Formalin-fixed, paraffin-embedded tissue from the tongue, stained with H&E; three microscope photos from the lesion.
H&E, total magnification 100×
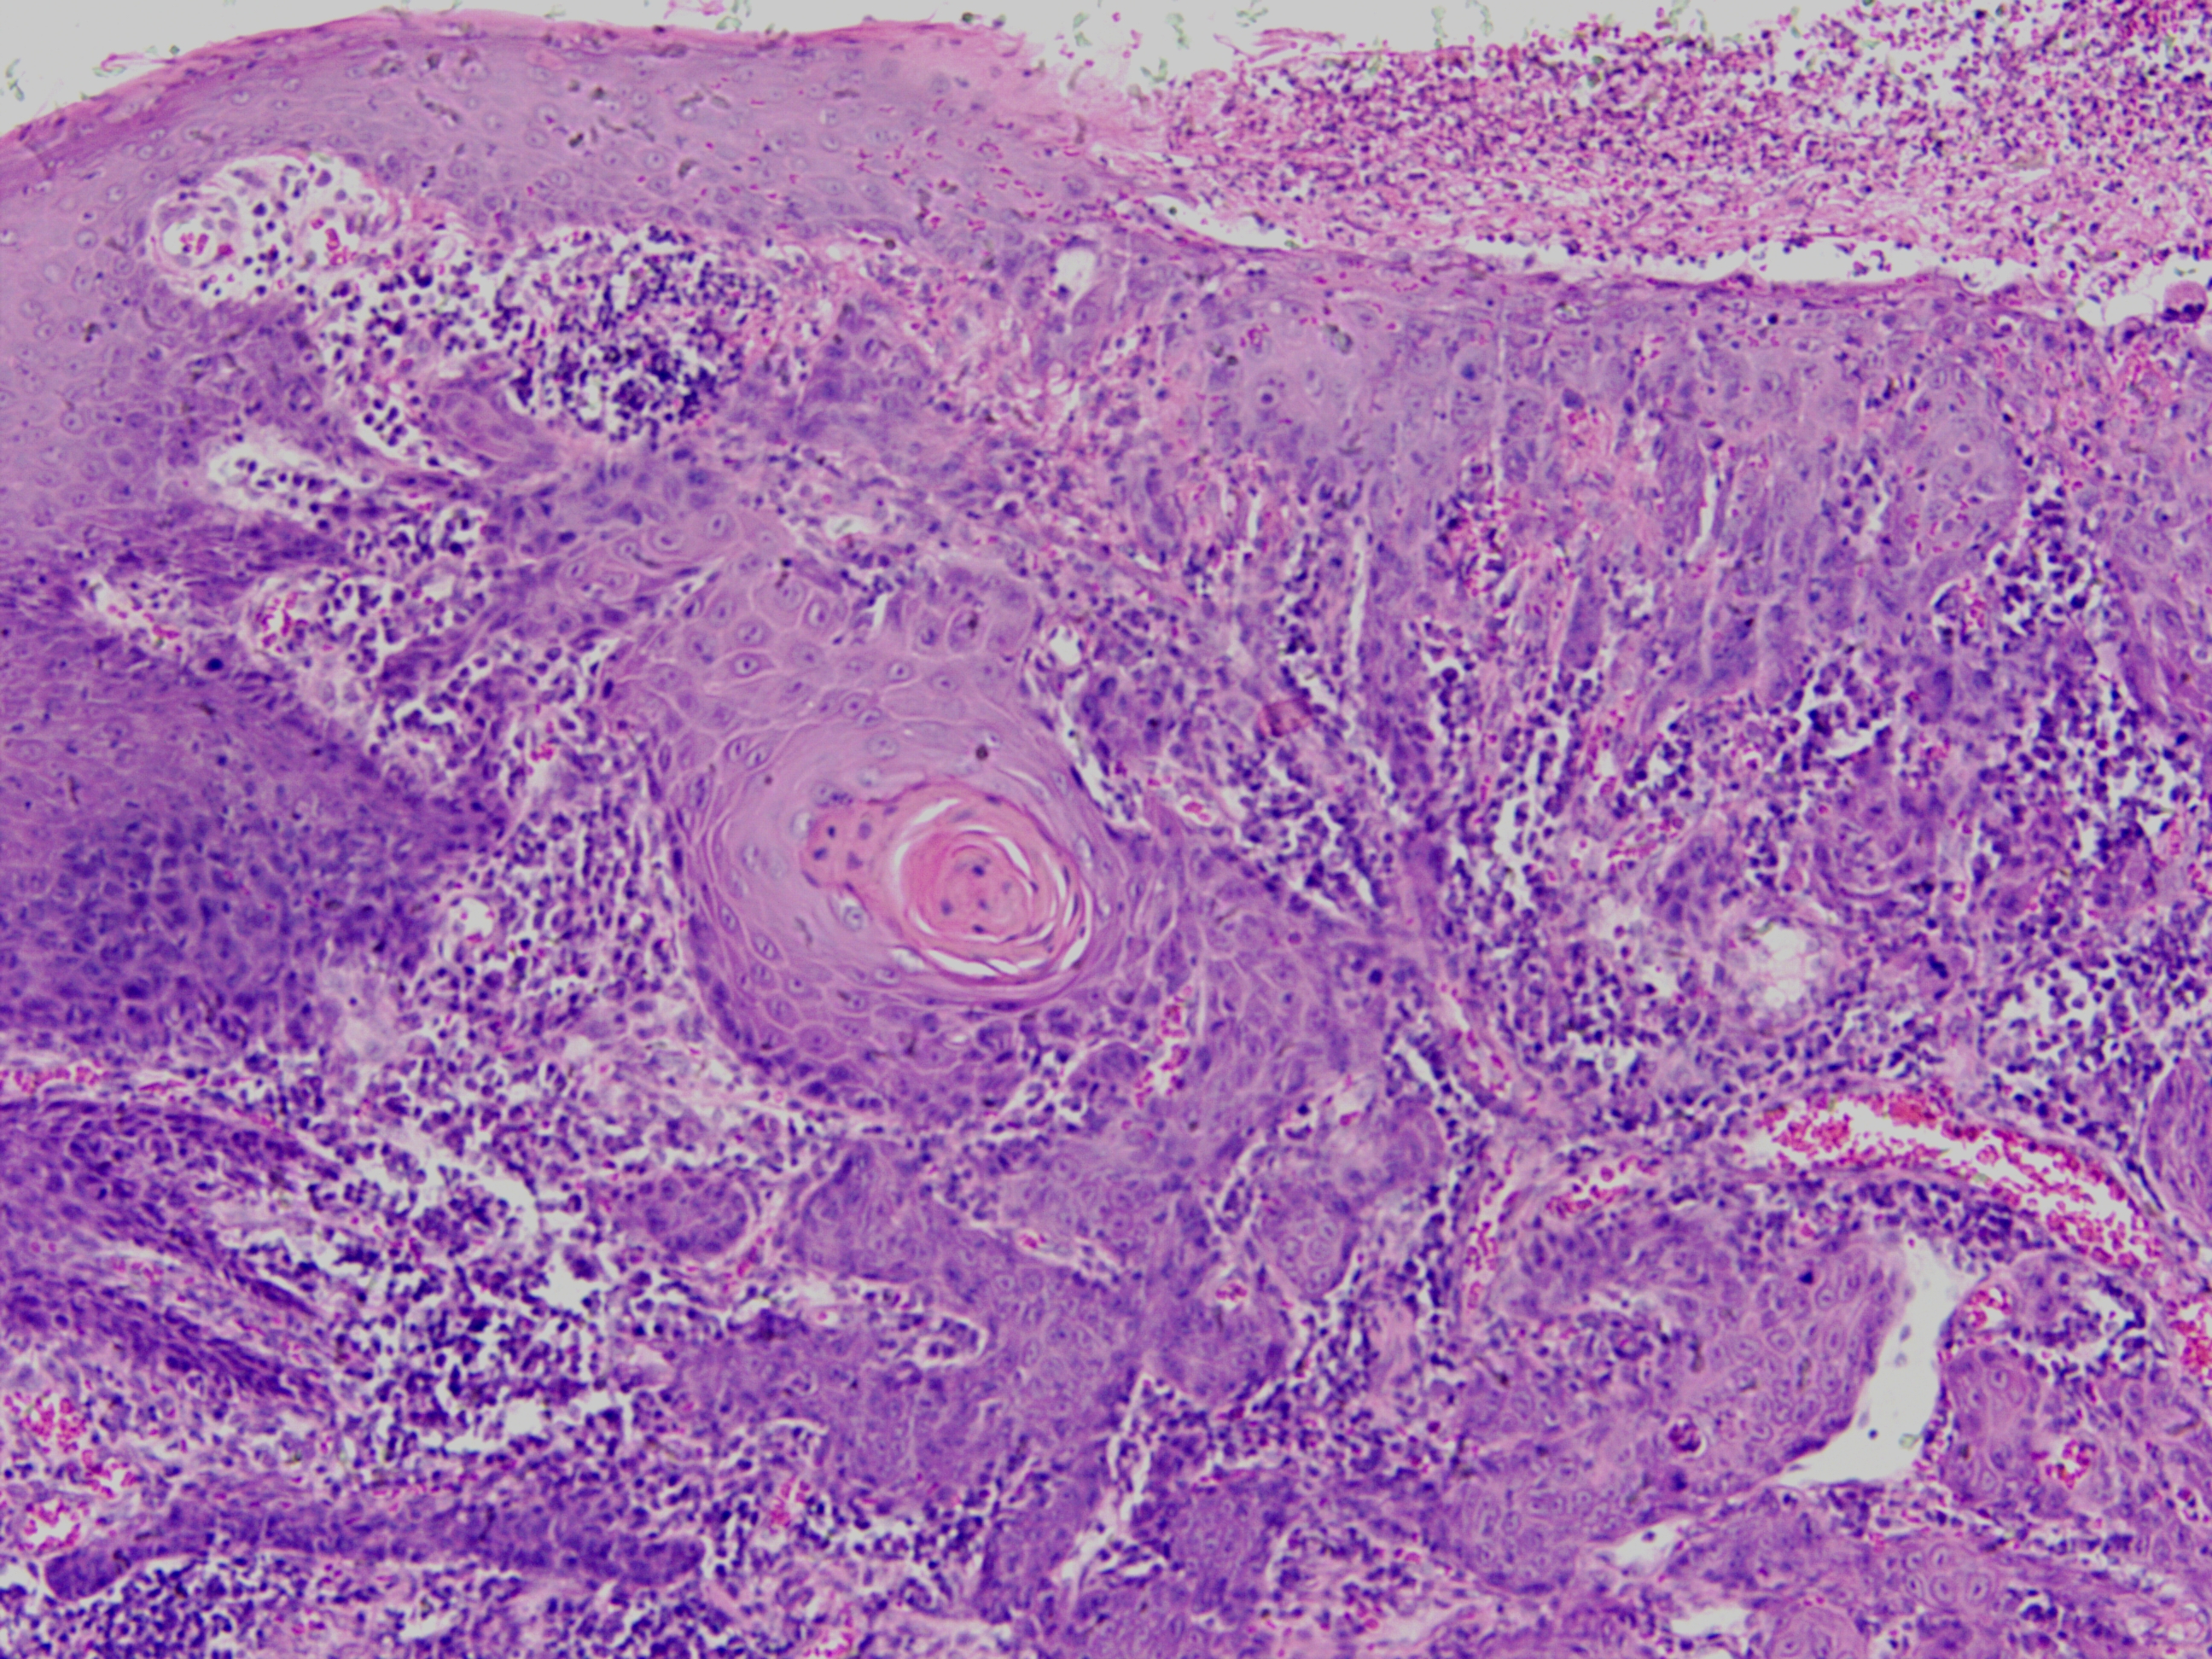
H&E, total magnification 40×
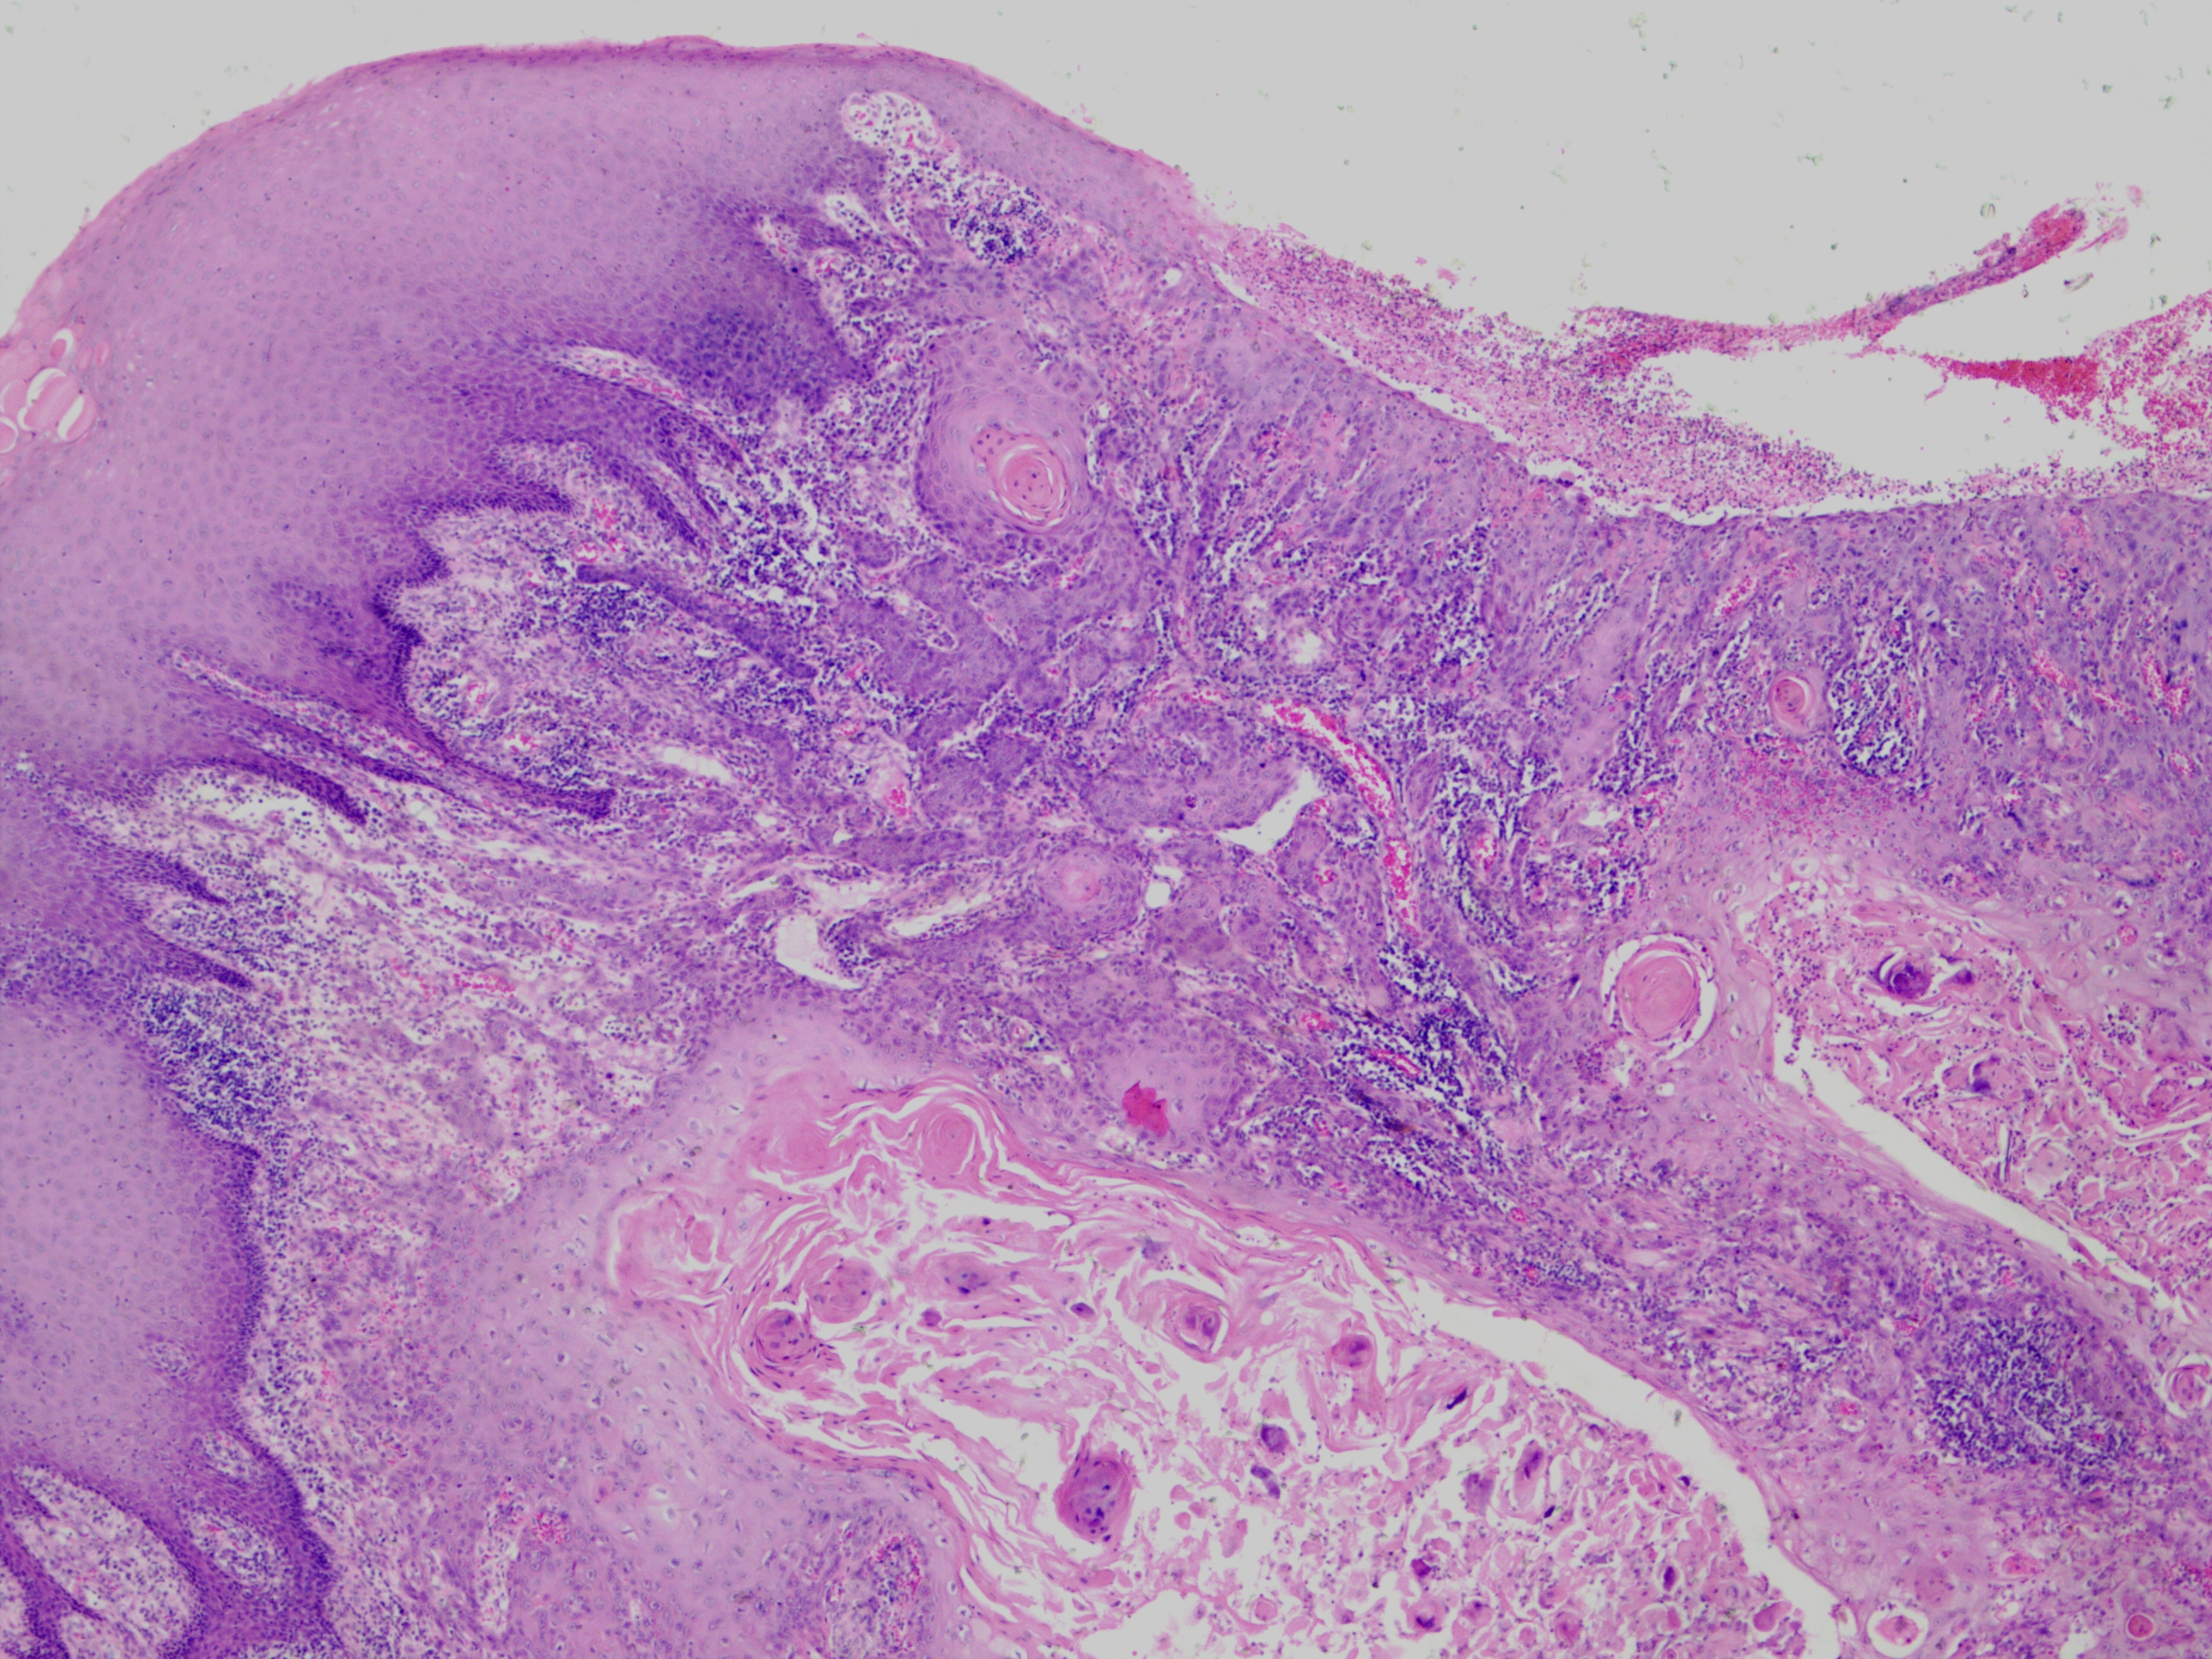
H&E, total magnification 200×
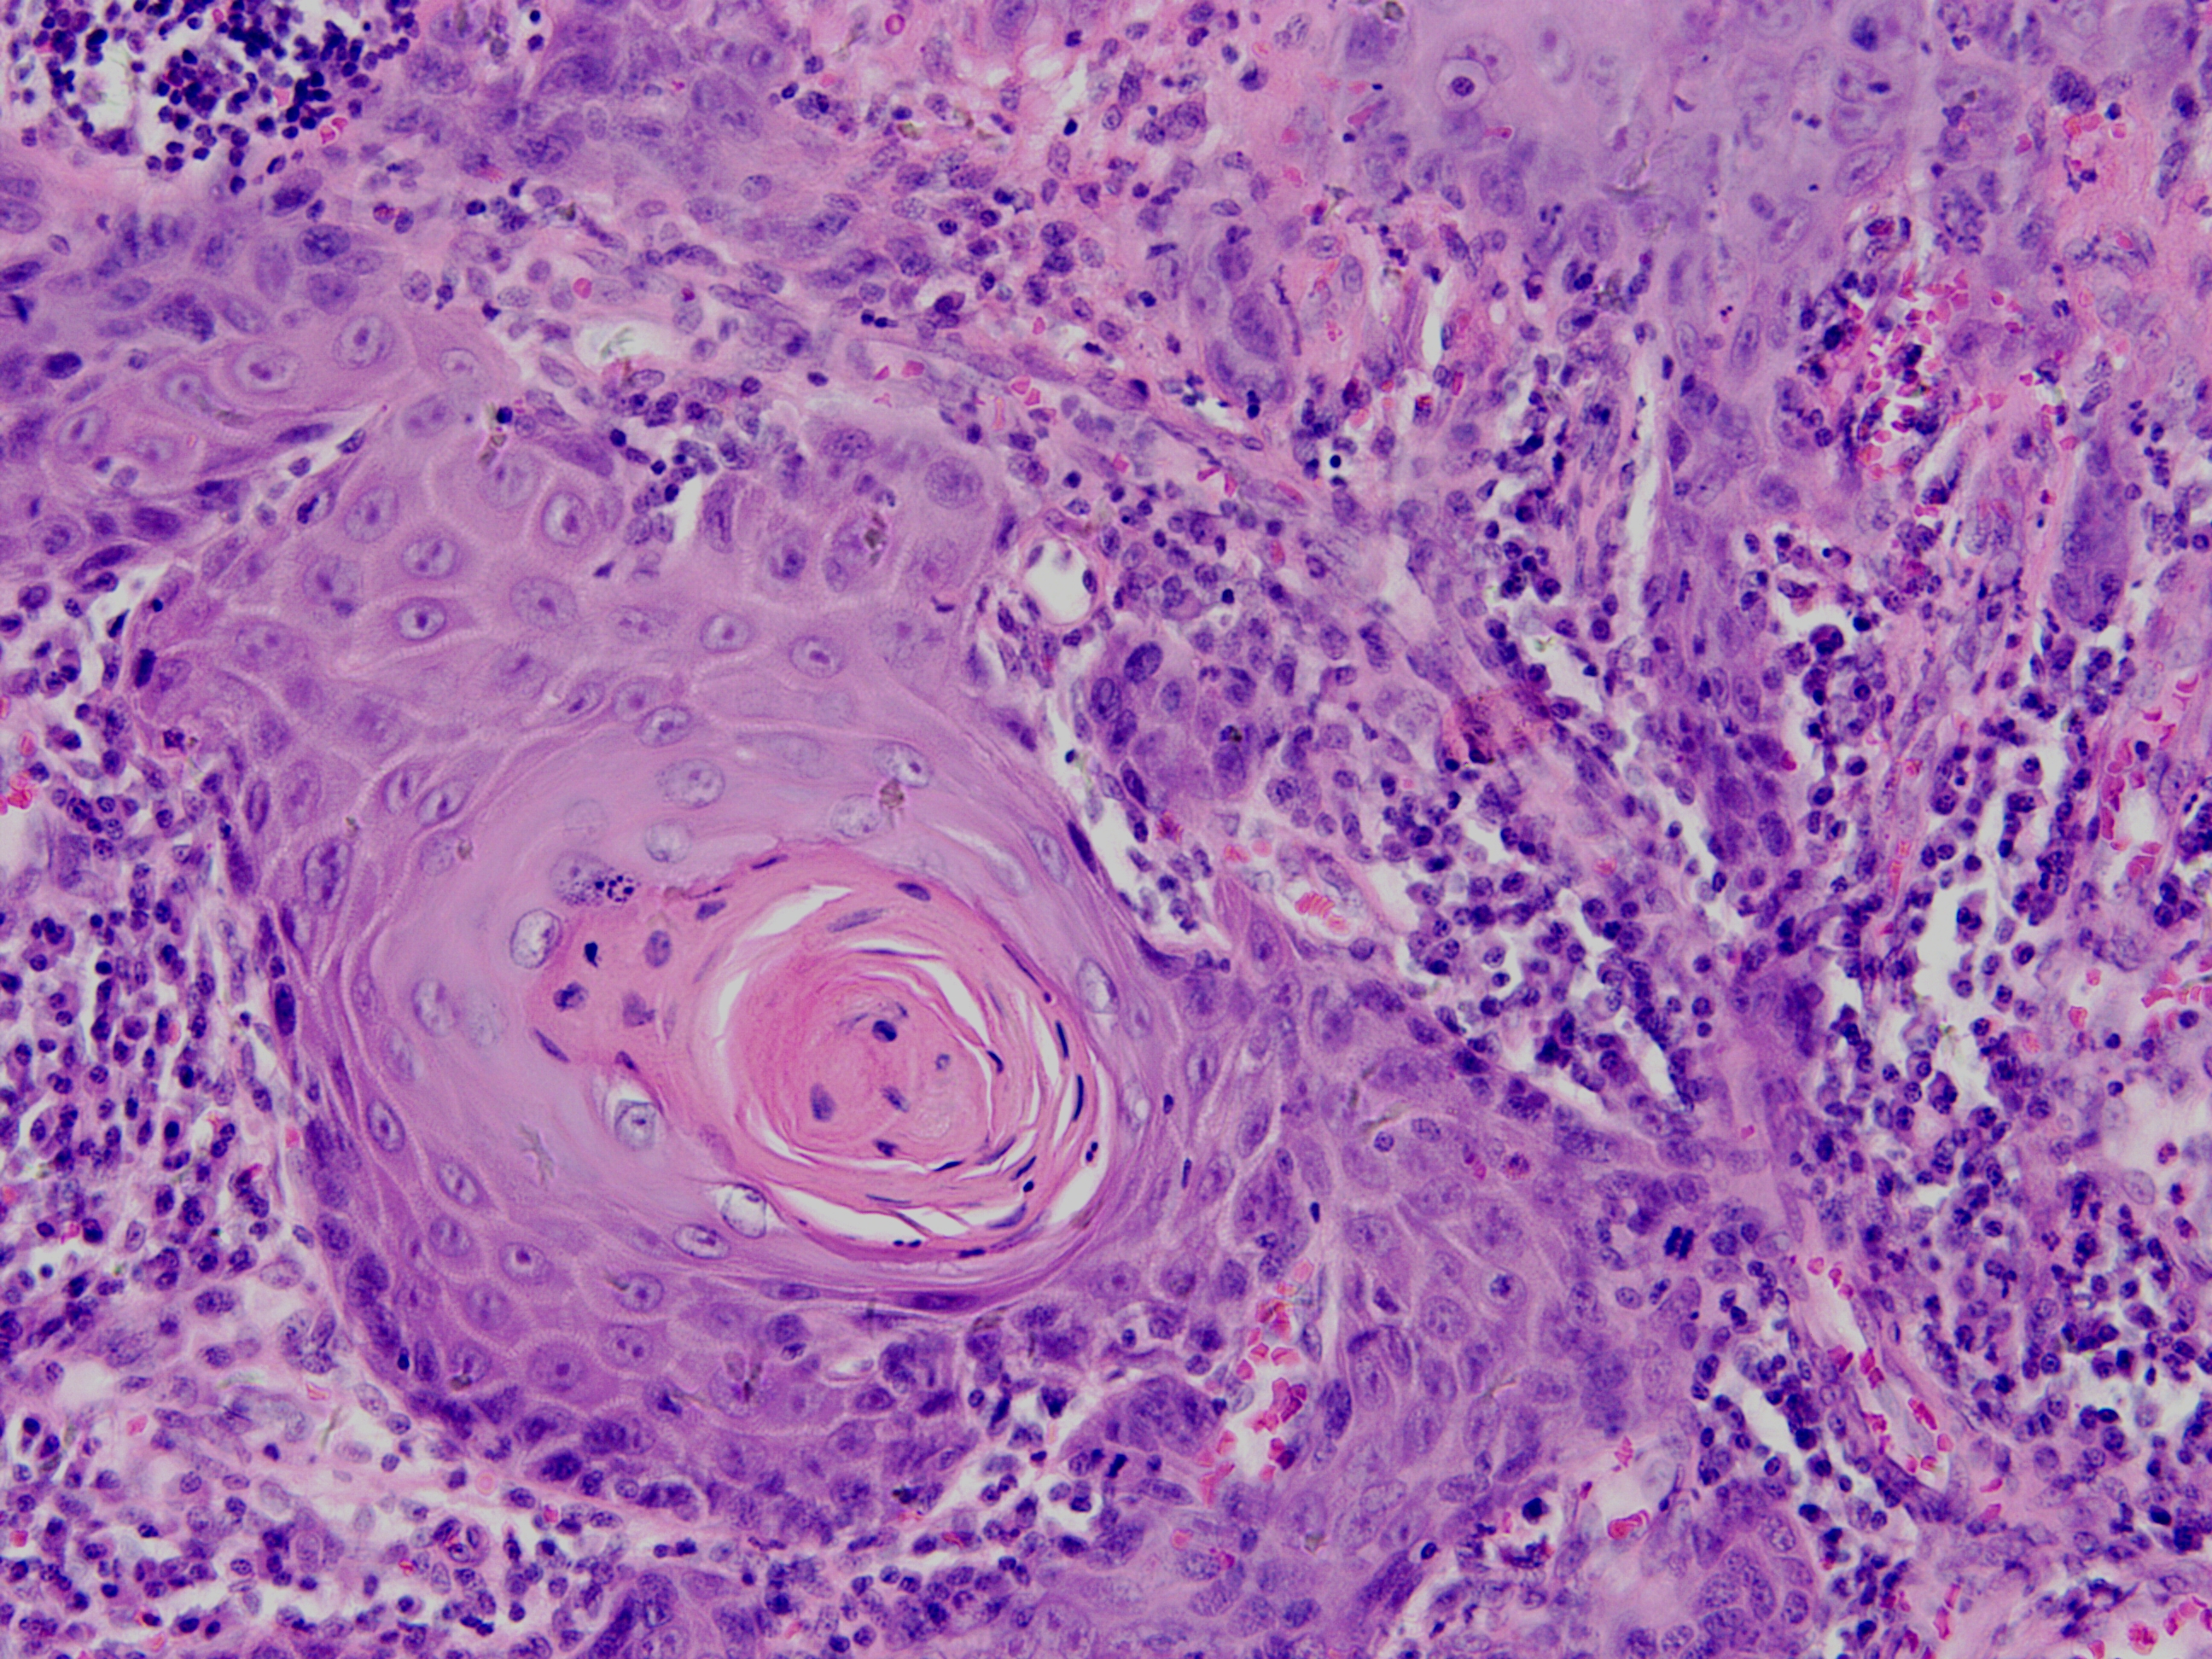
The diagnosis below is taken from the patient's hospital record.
Diagnosis: squamous cell carcinoma